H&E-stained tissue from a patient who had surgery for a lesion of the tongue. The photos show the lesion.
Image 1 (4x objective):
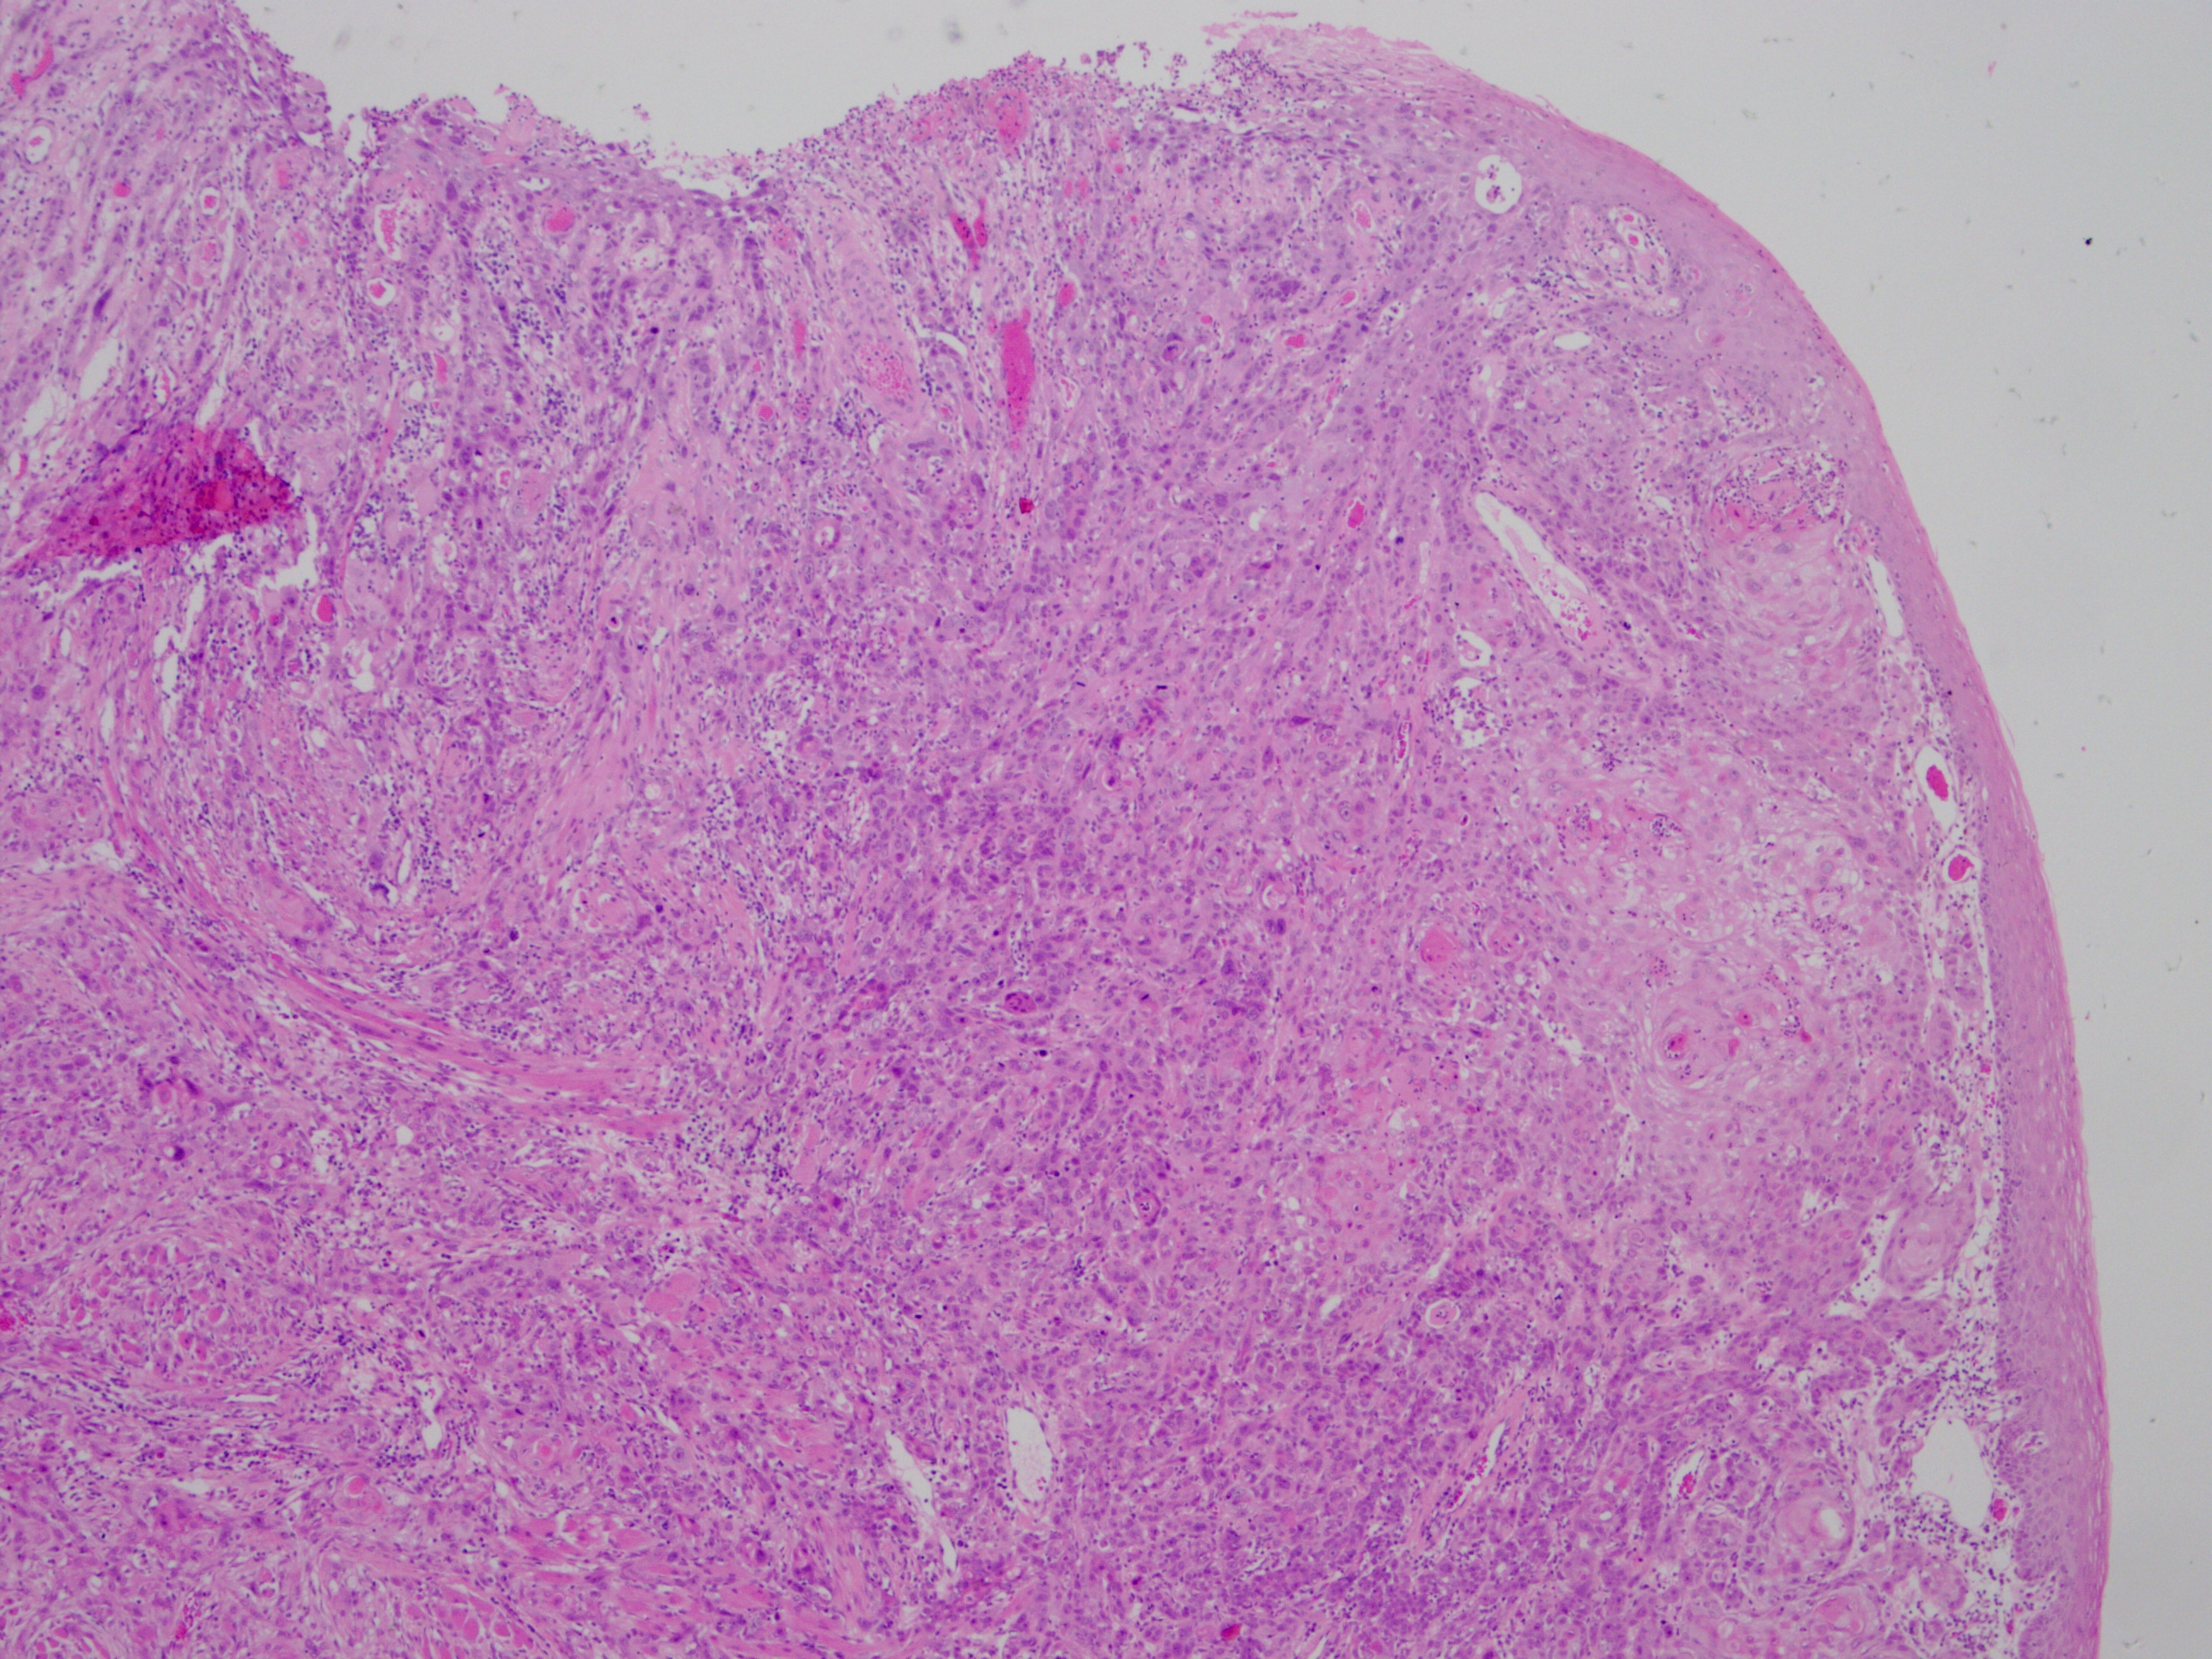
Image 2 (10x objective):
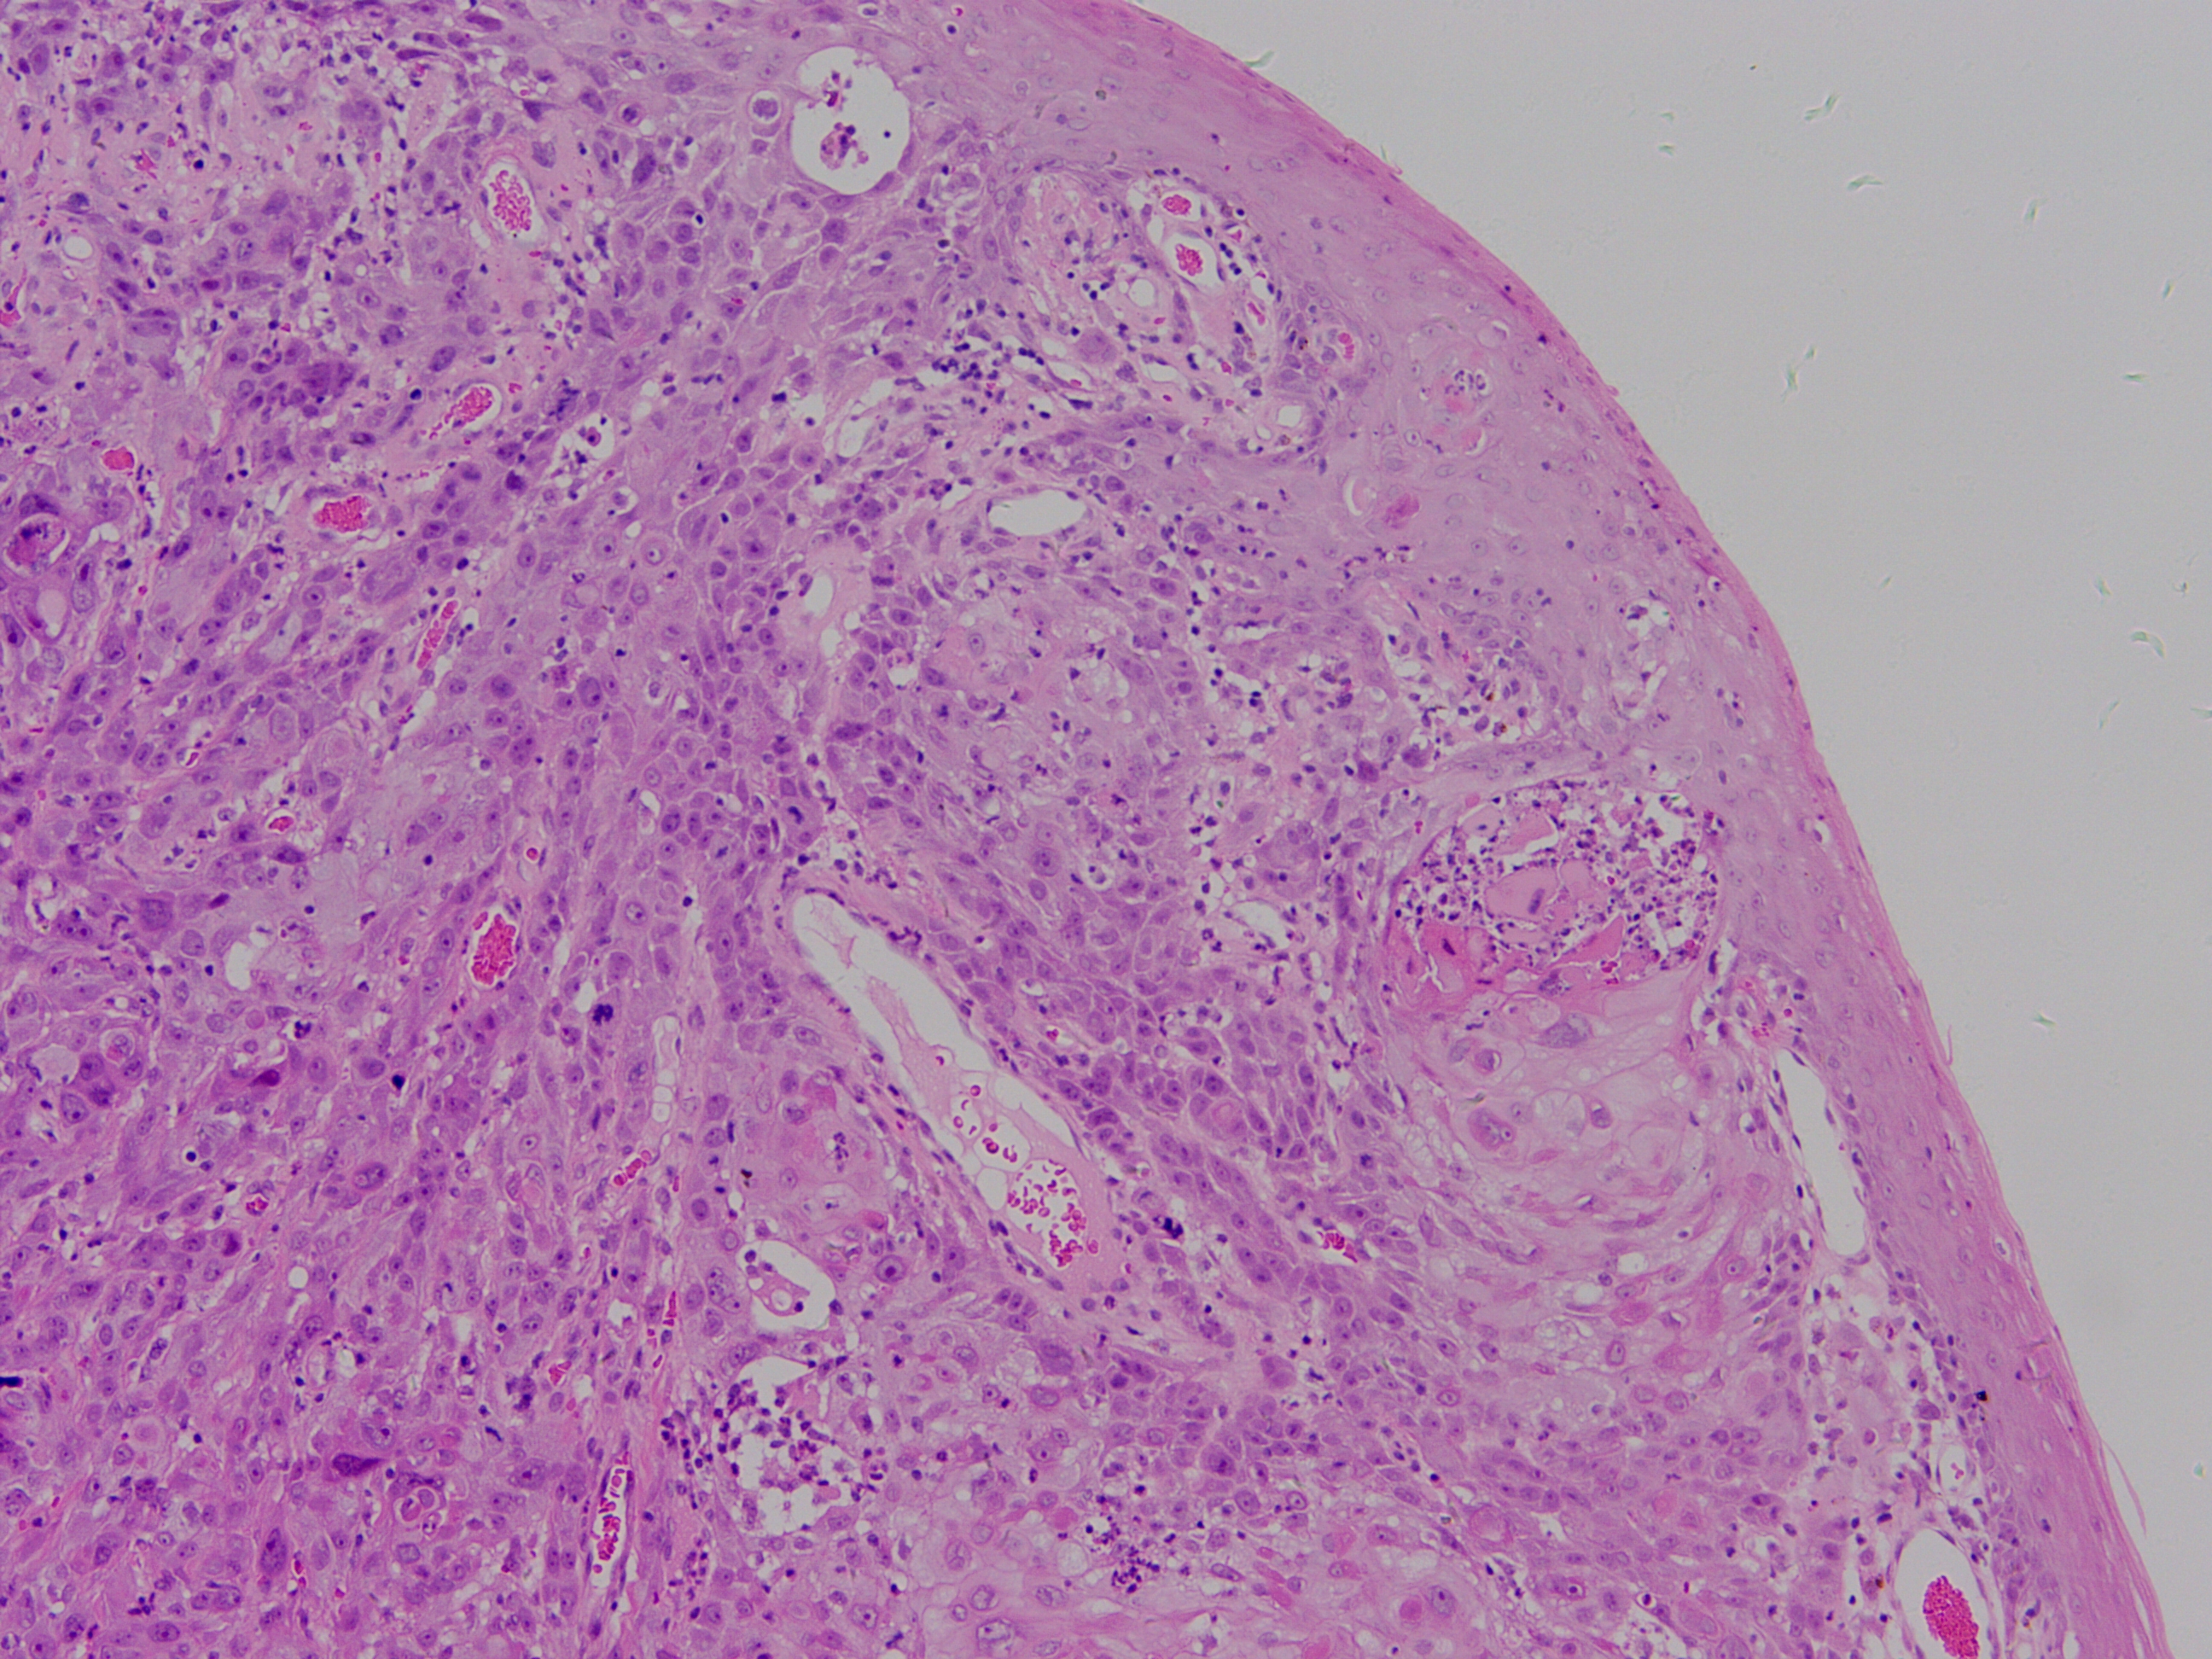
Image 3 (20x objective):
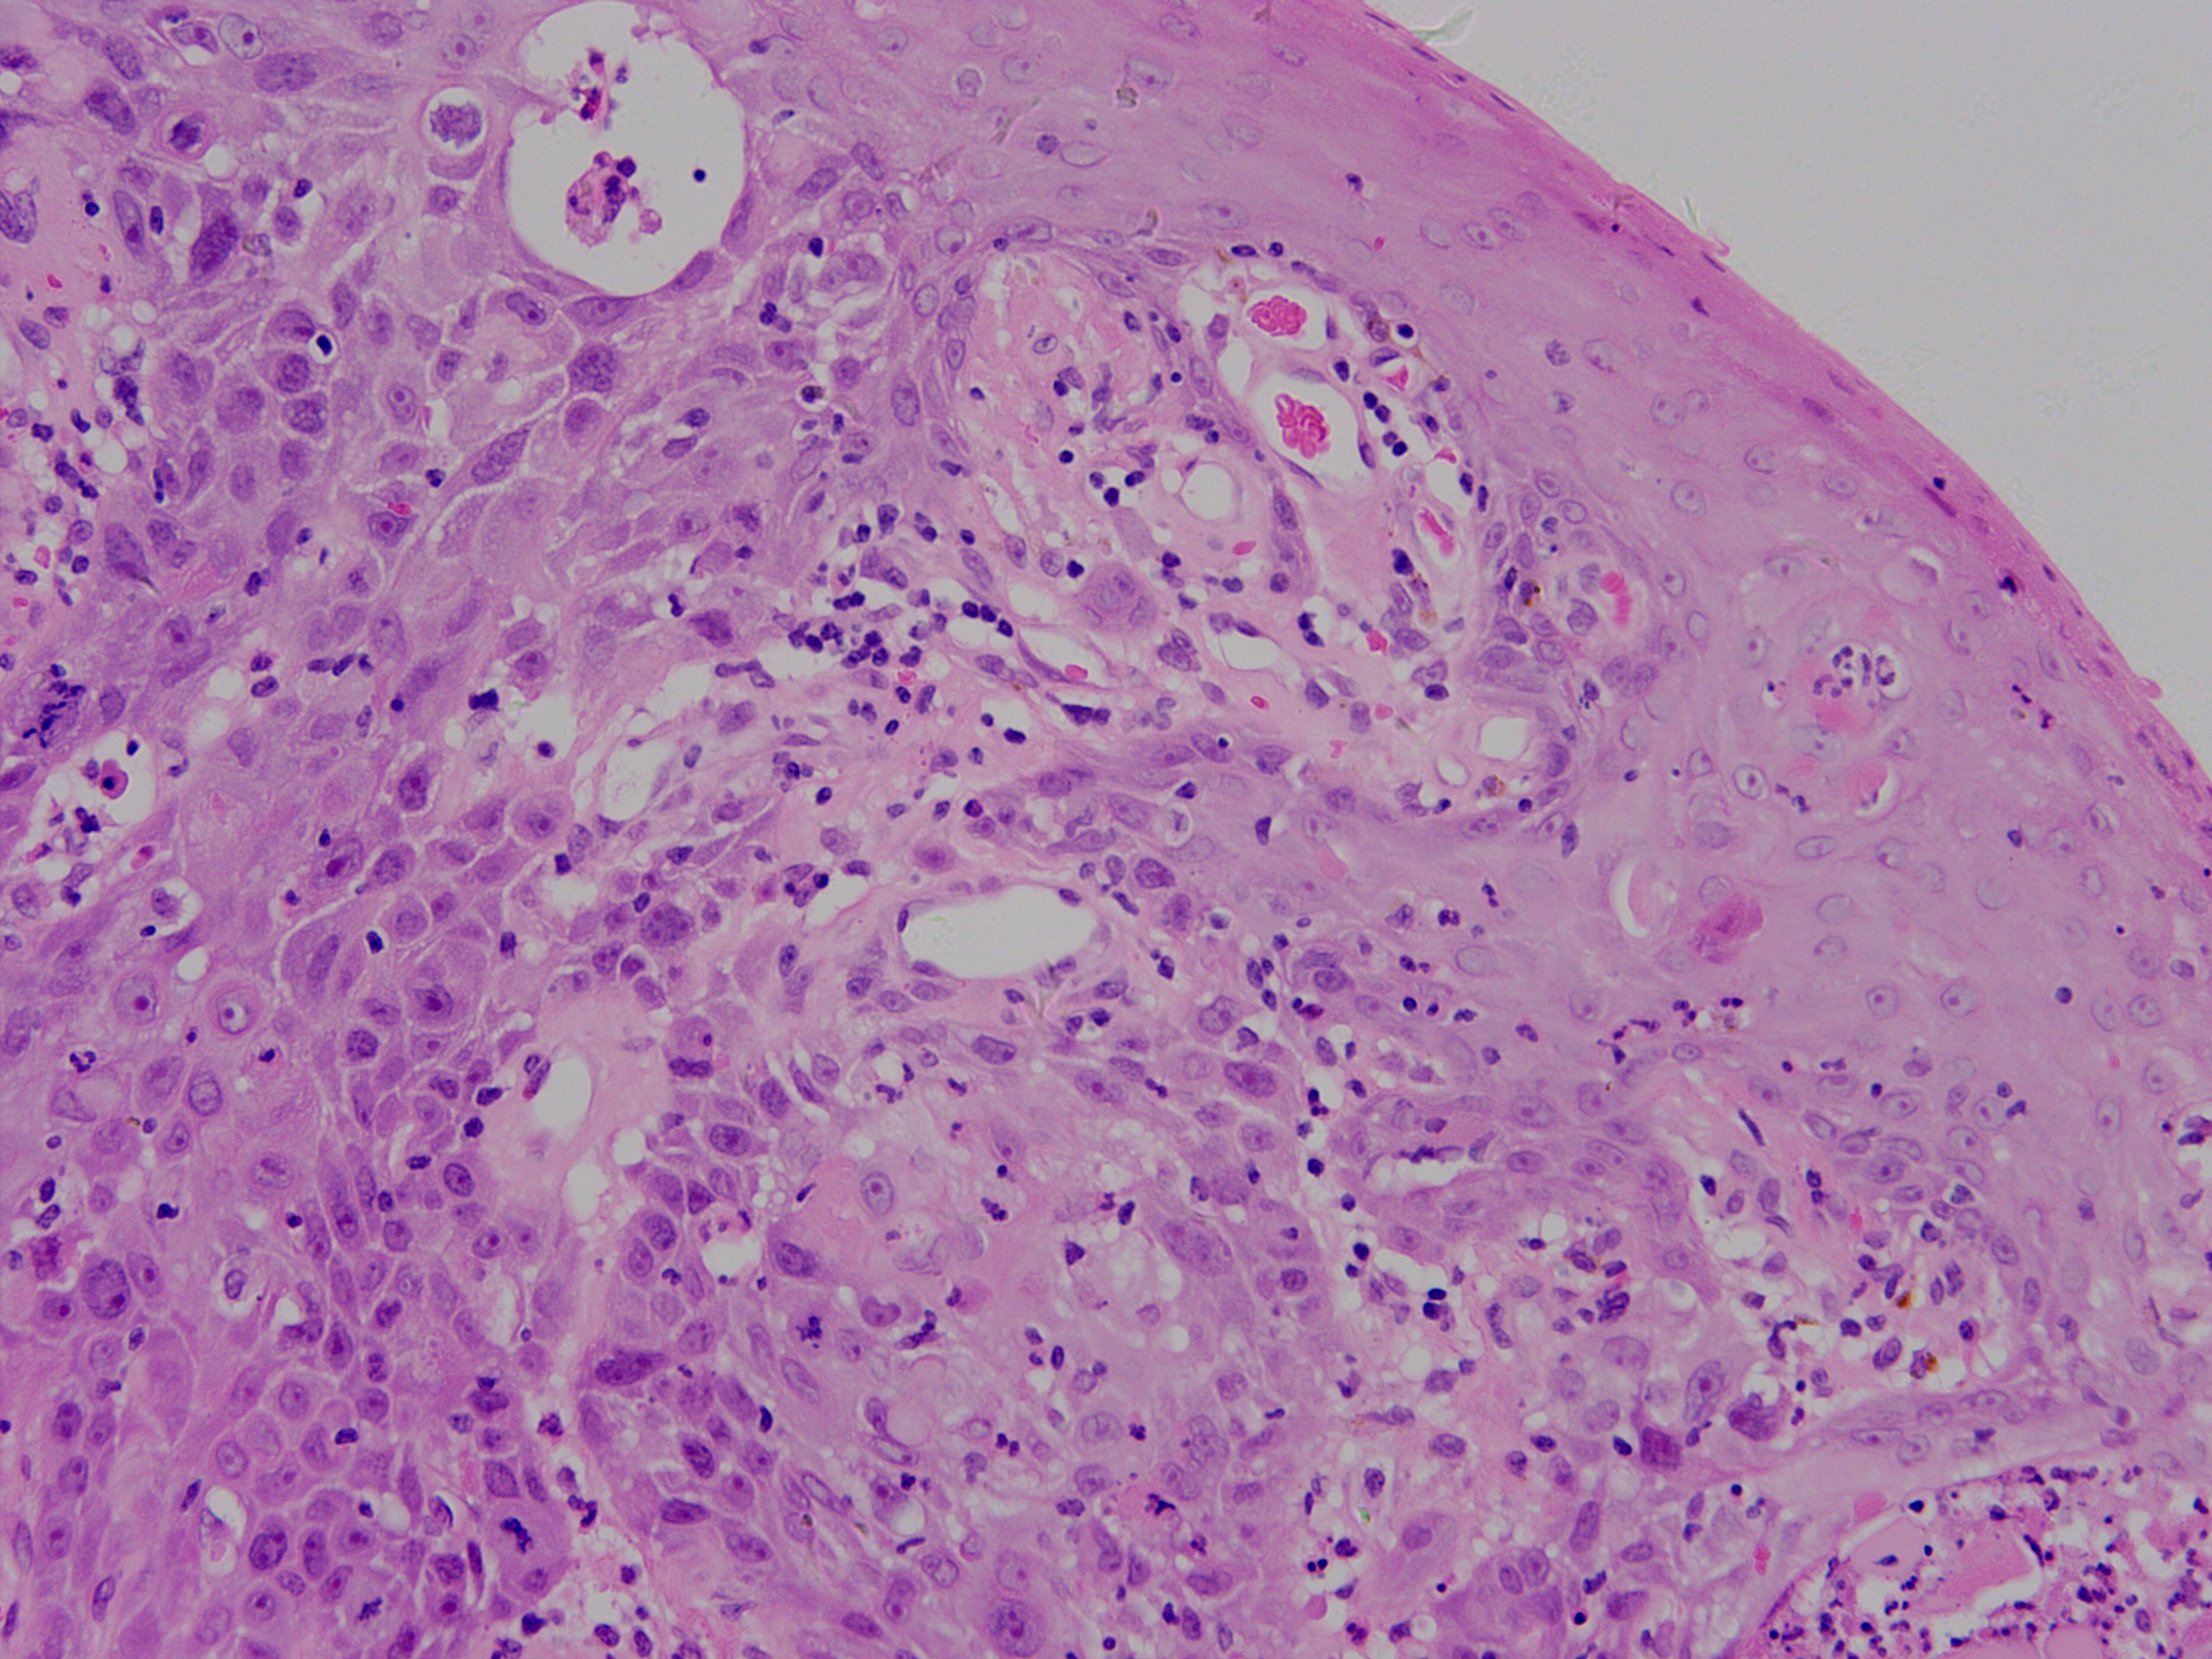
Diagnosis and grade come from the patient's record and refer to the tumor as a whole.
Diagnosis: squamous cell carcinoma
Histologic grade: poorly differentiated